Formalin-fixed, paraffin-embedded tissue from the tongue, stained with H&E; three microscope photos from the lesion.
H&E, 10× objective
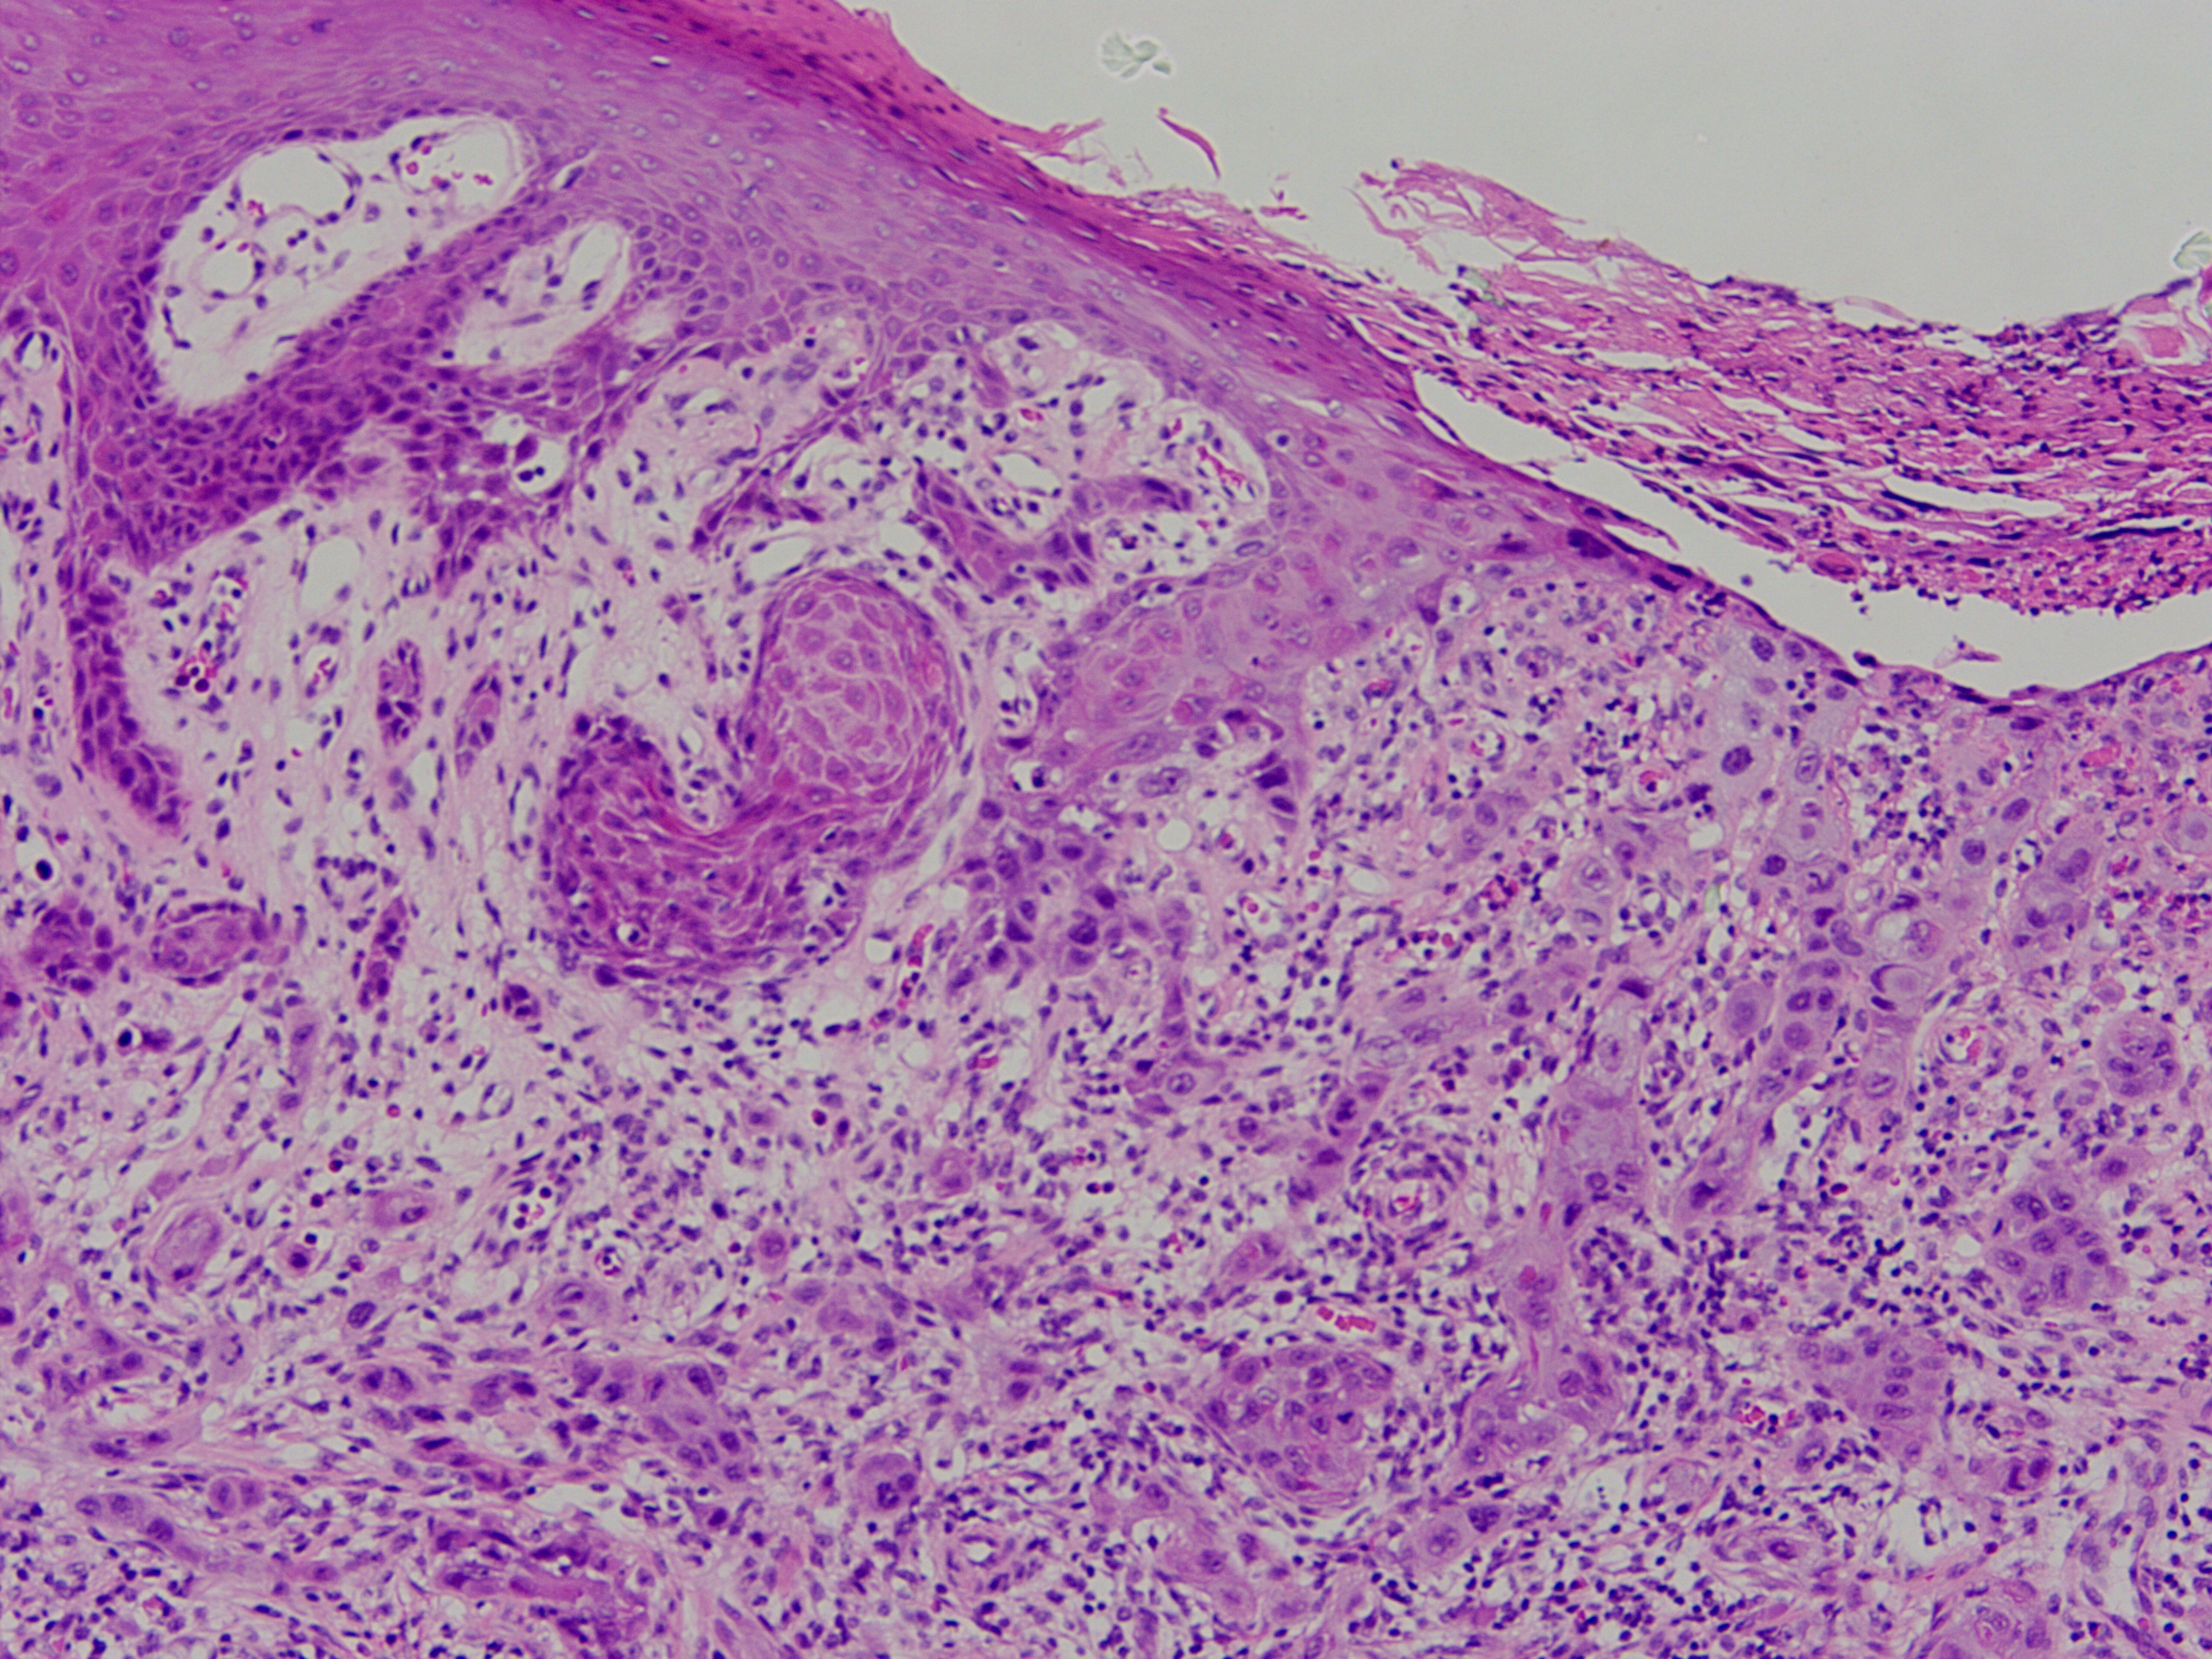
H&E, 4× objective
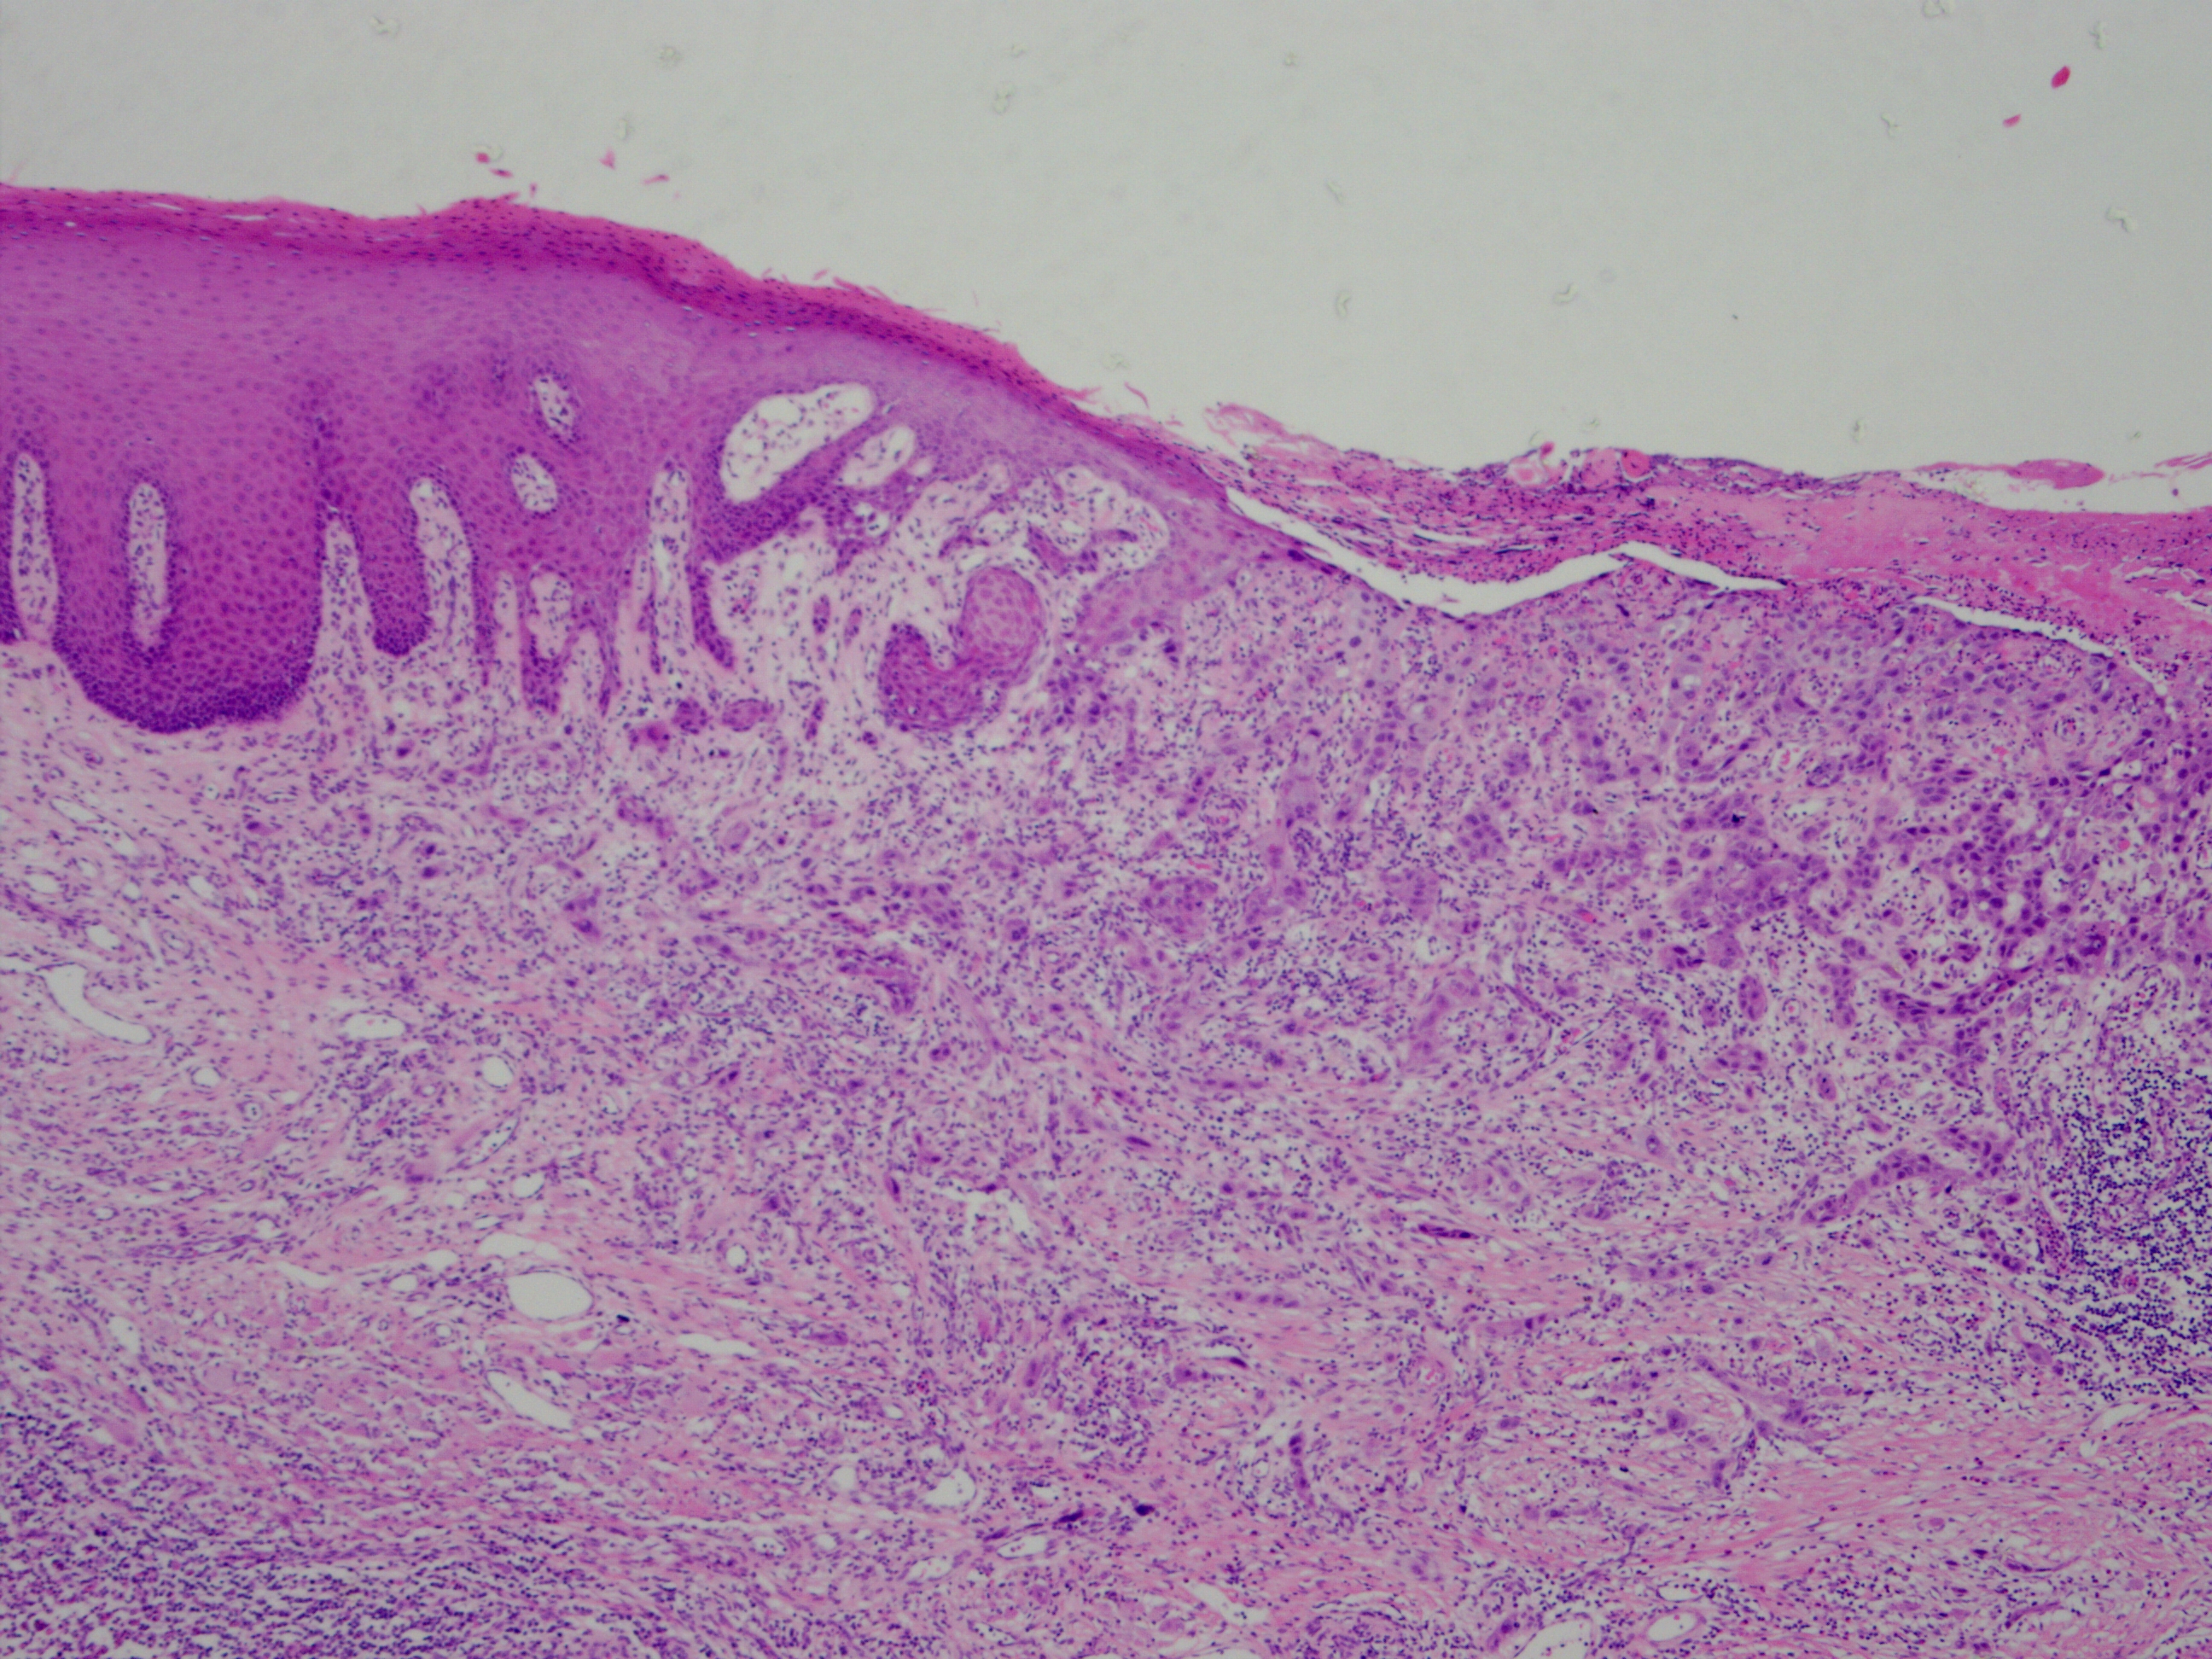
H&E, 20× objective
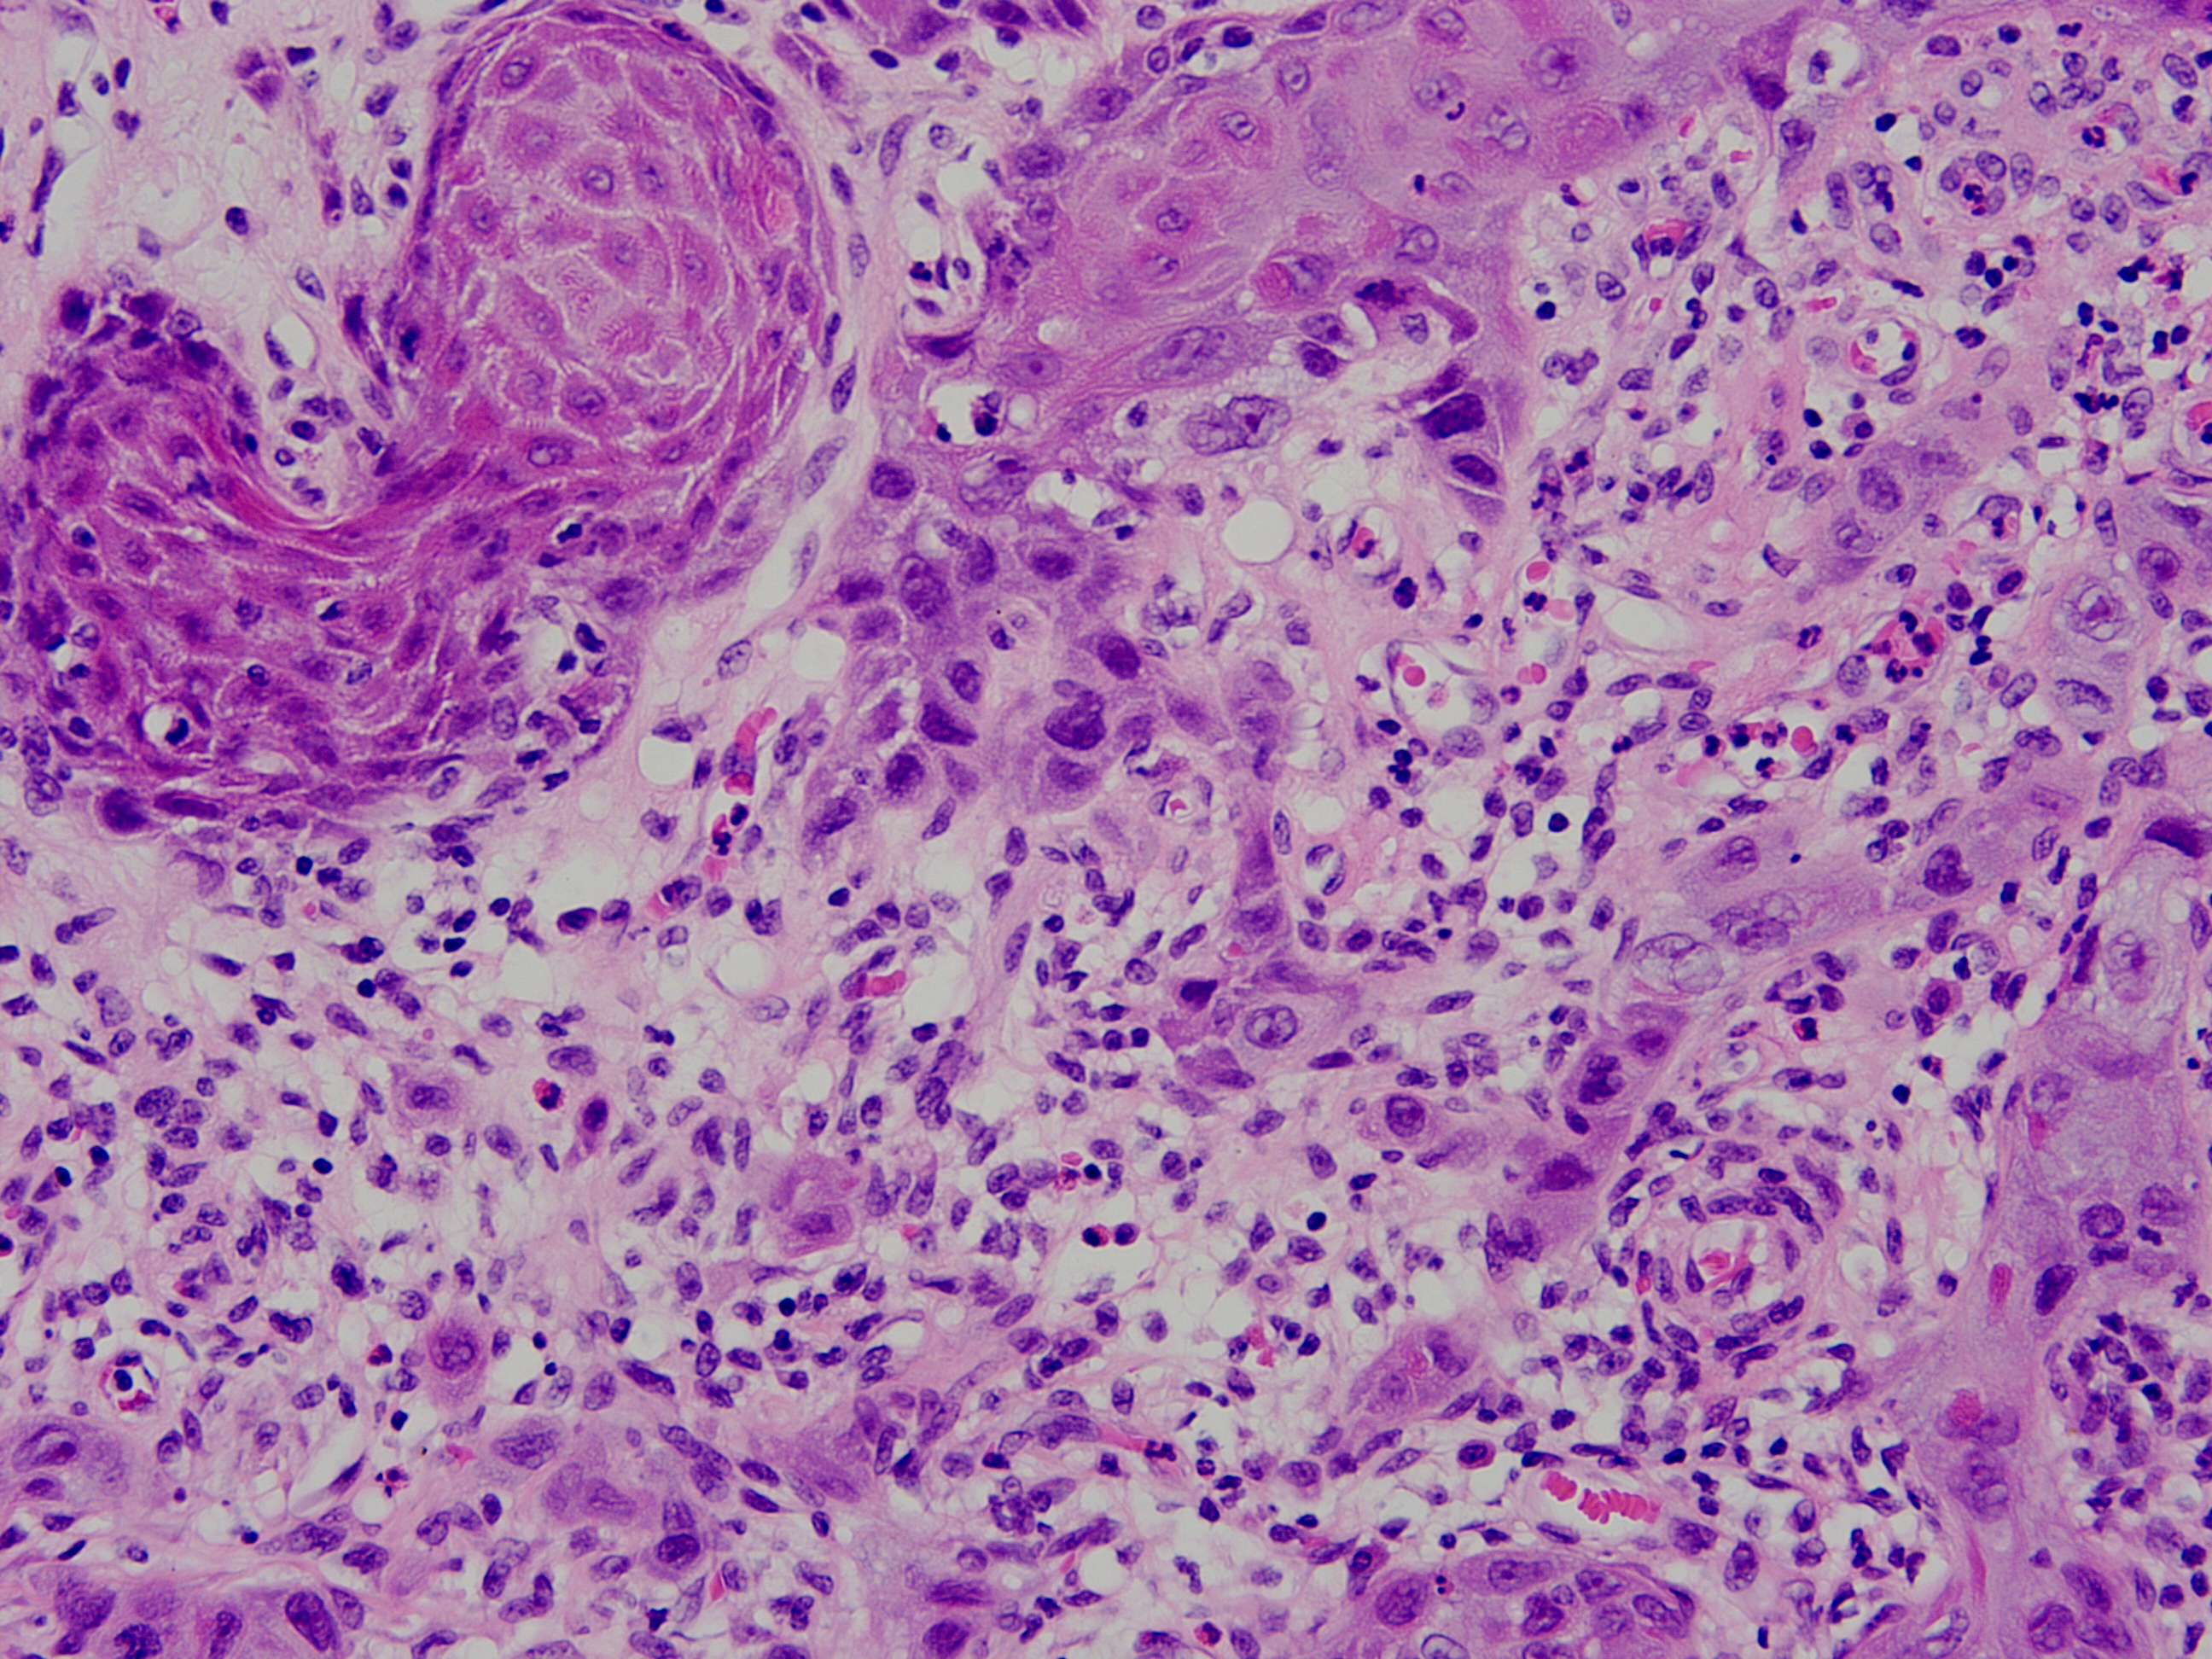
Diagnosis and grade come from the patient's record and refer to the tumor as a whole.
{
  "diagnosis": "oral squamous cell carcinoma",
  "differentiation": "moderately differentiated"
}